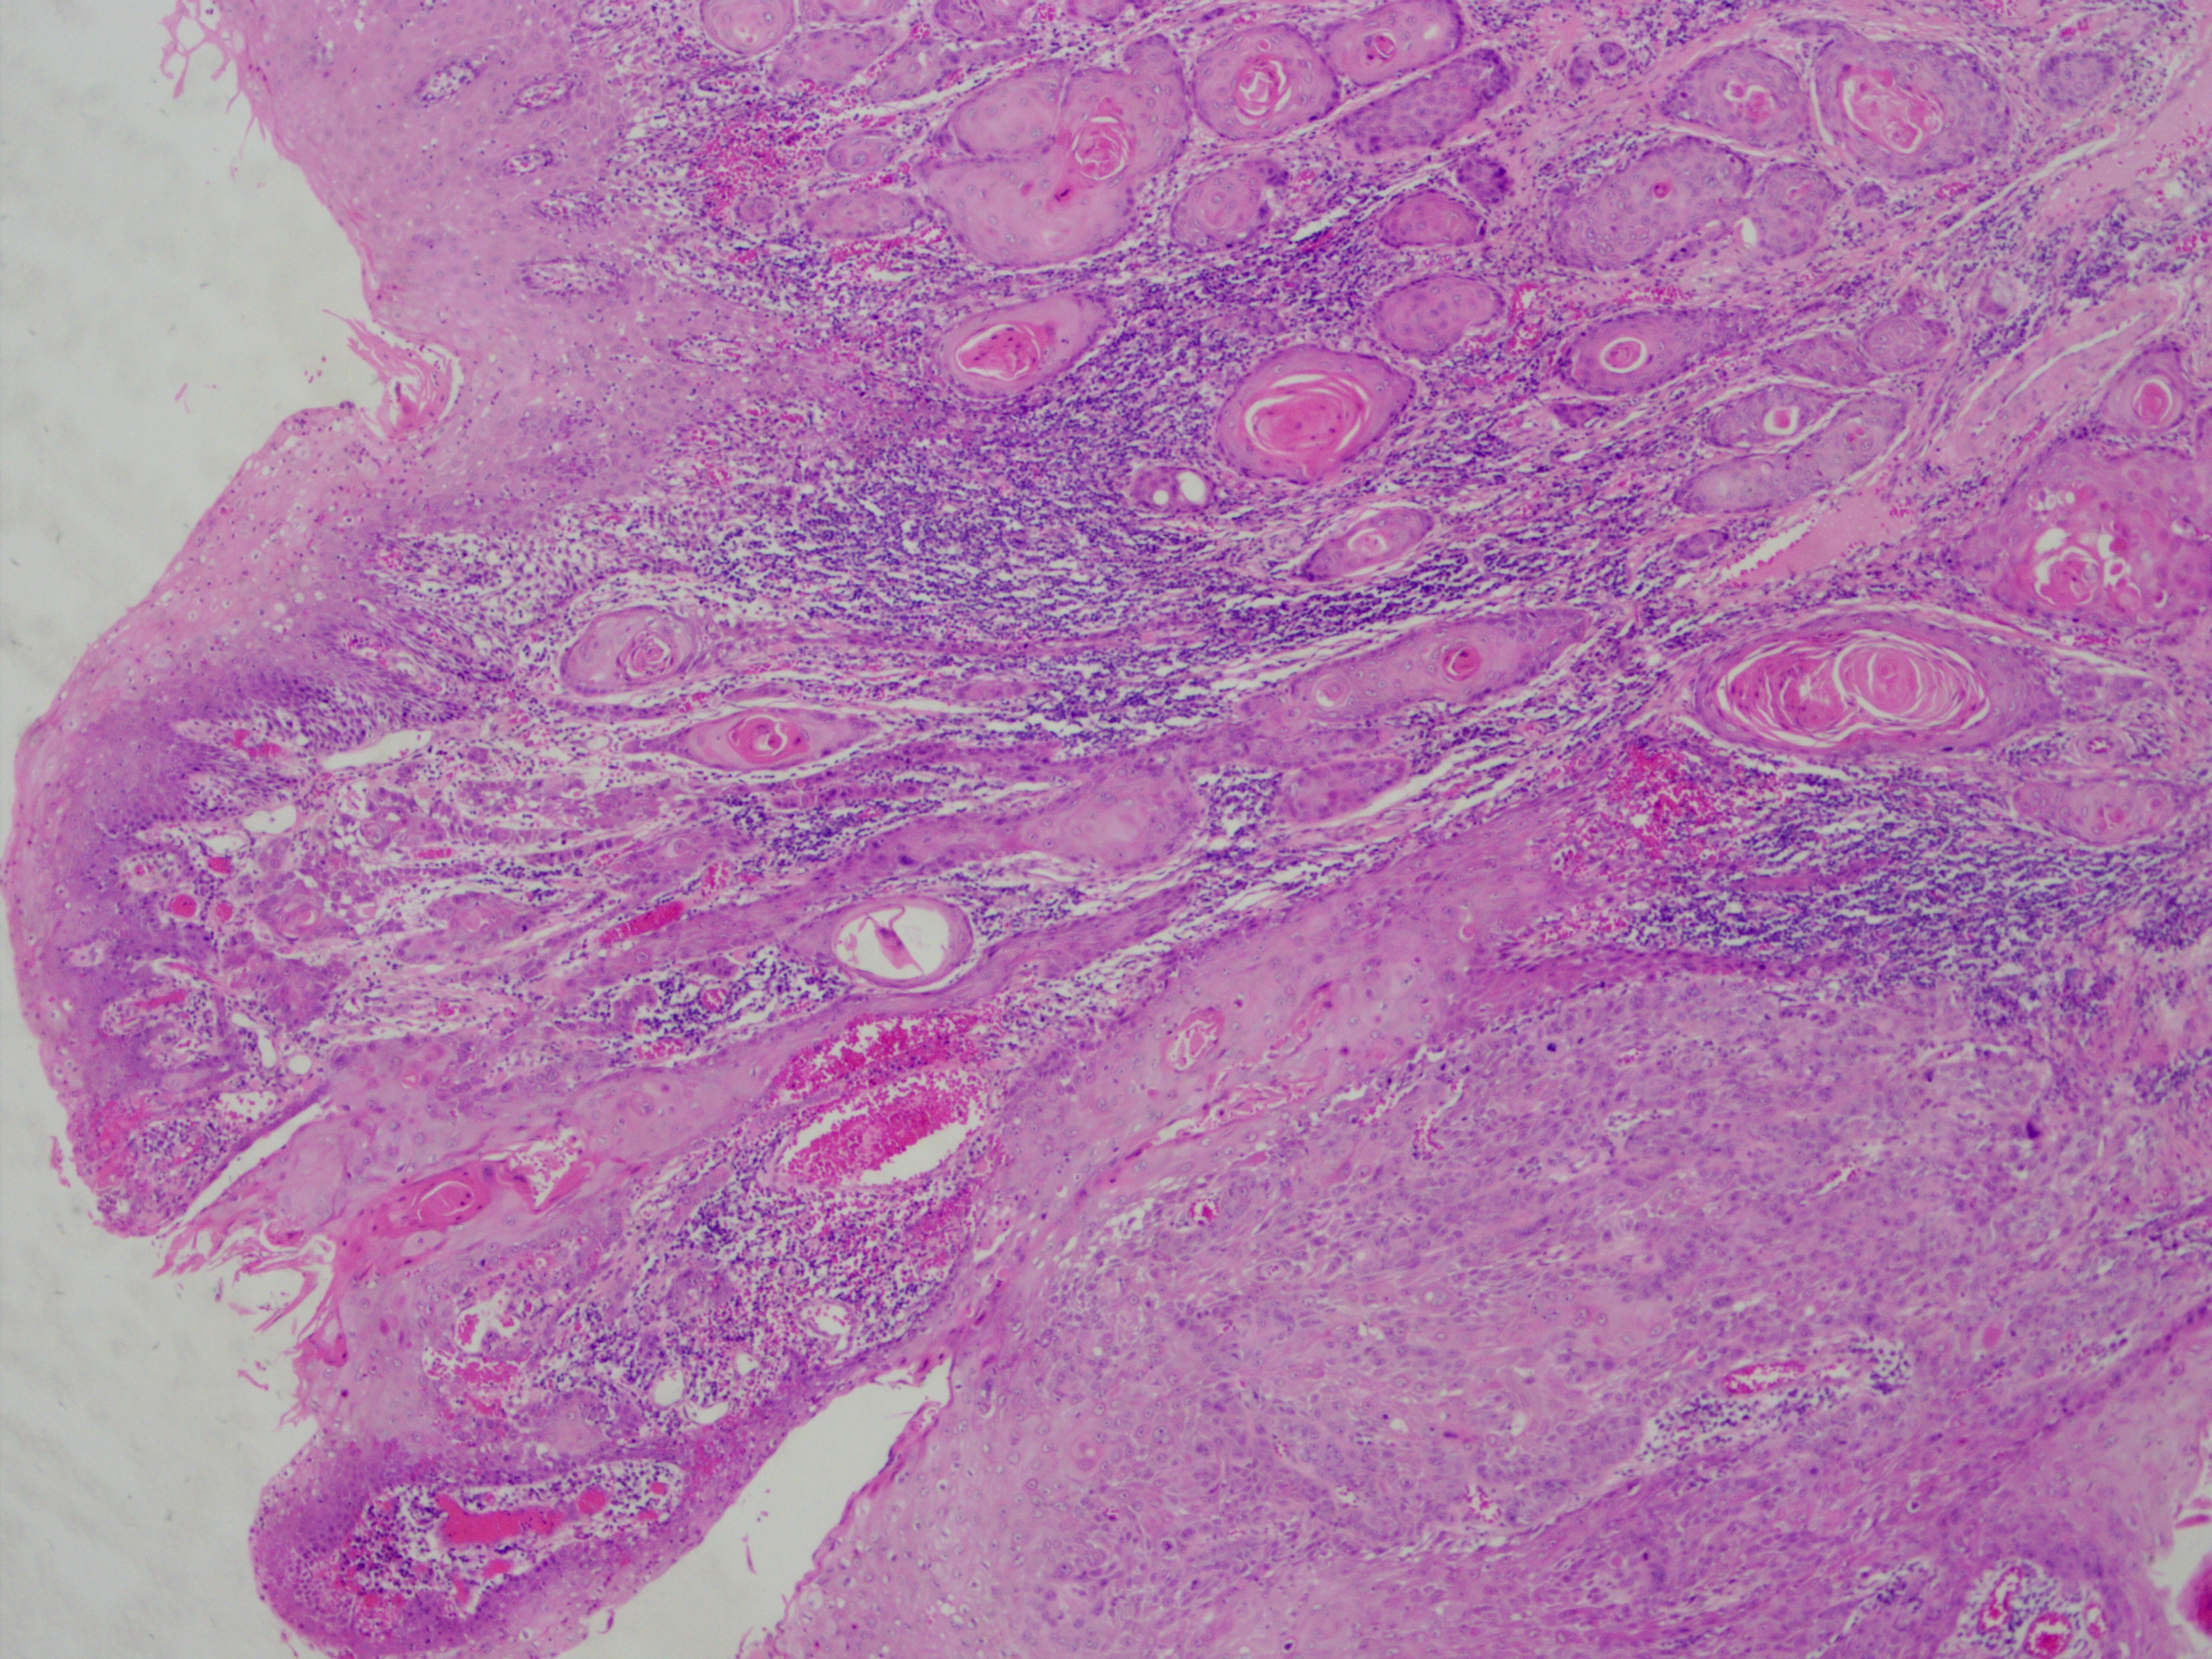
View 1: ×40.
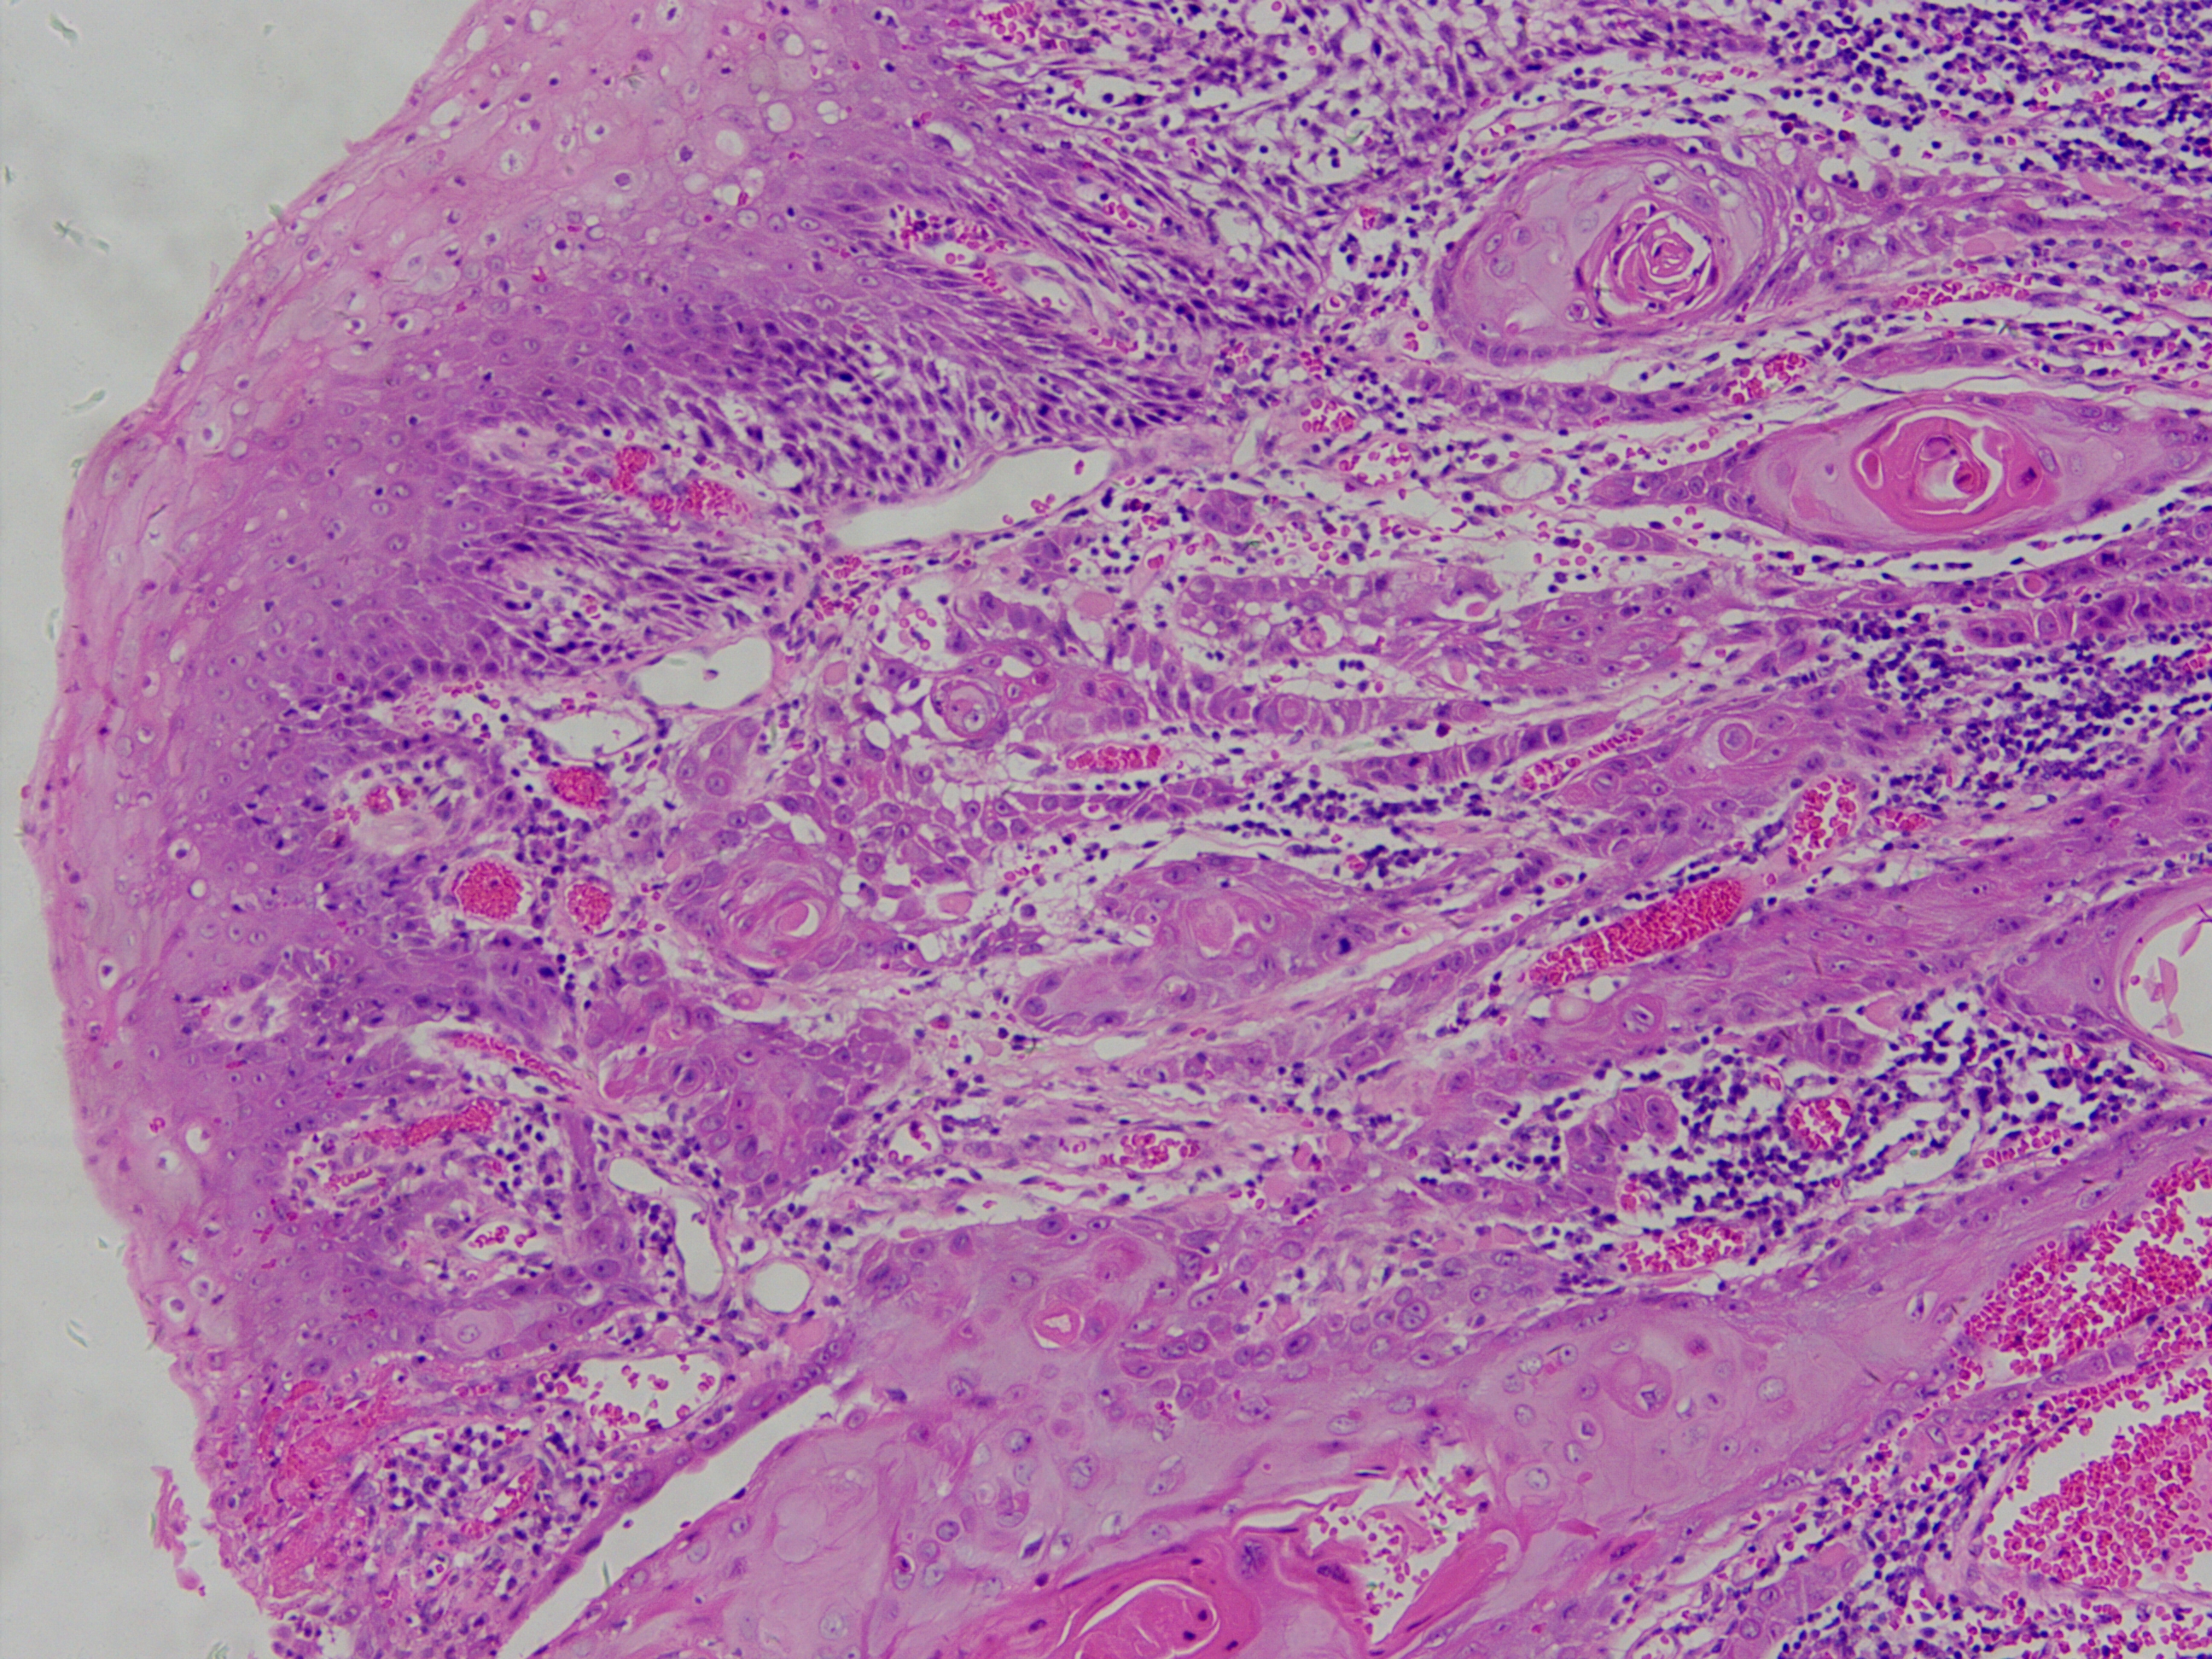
View 2: ×100.
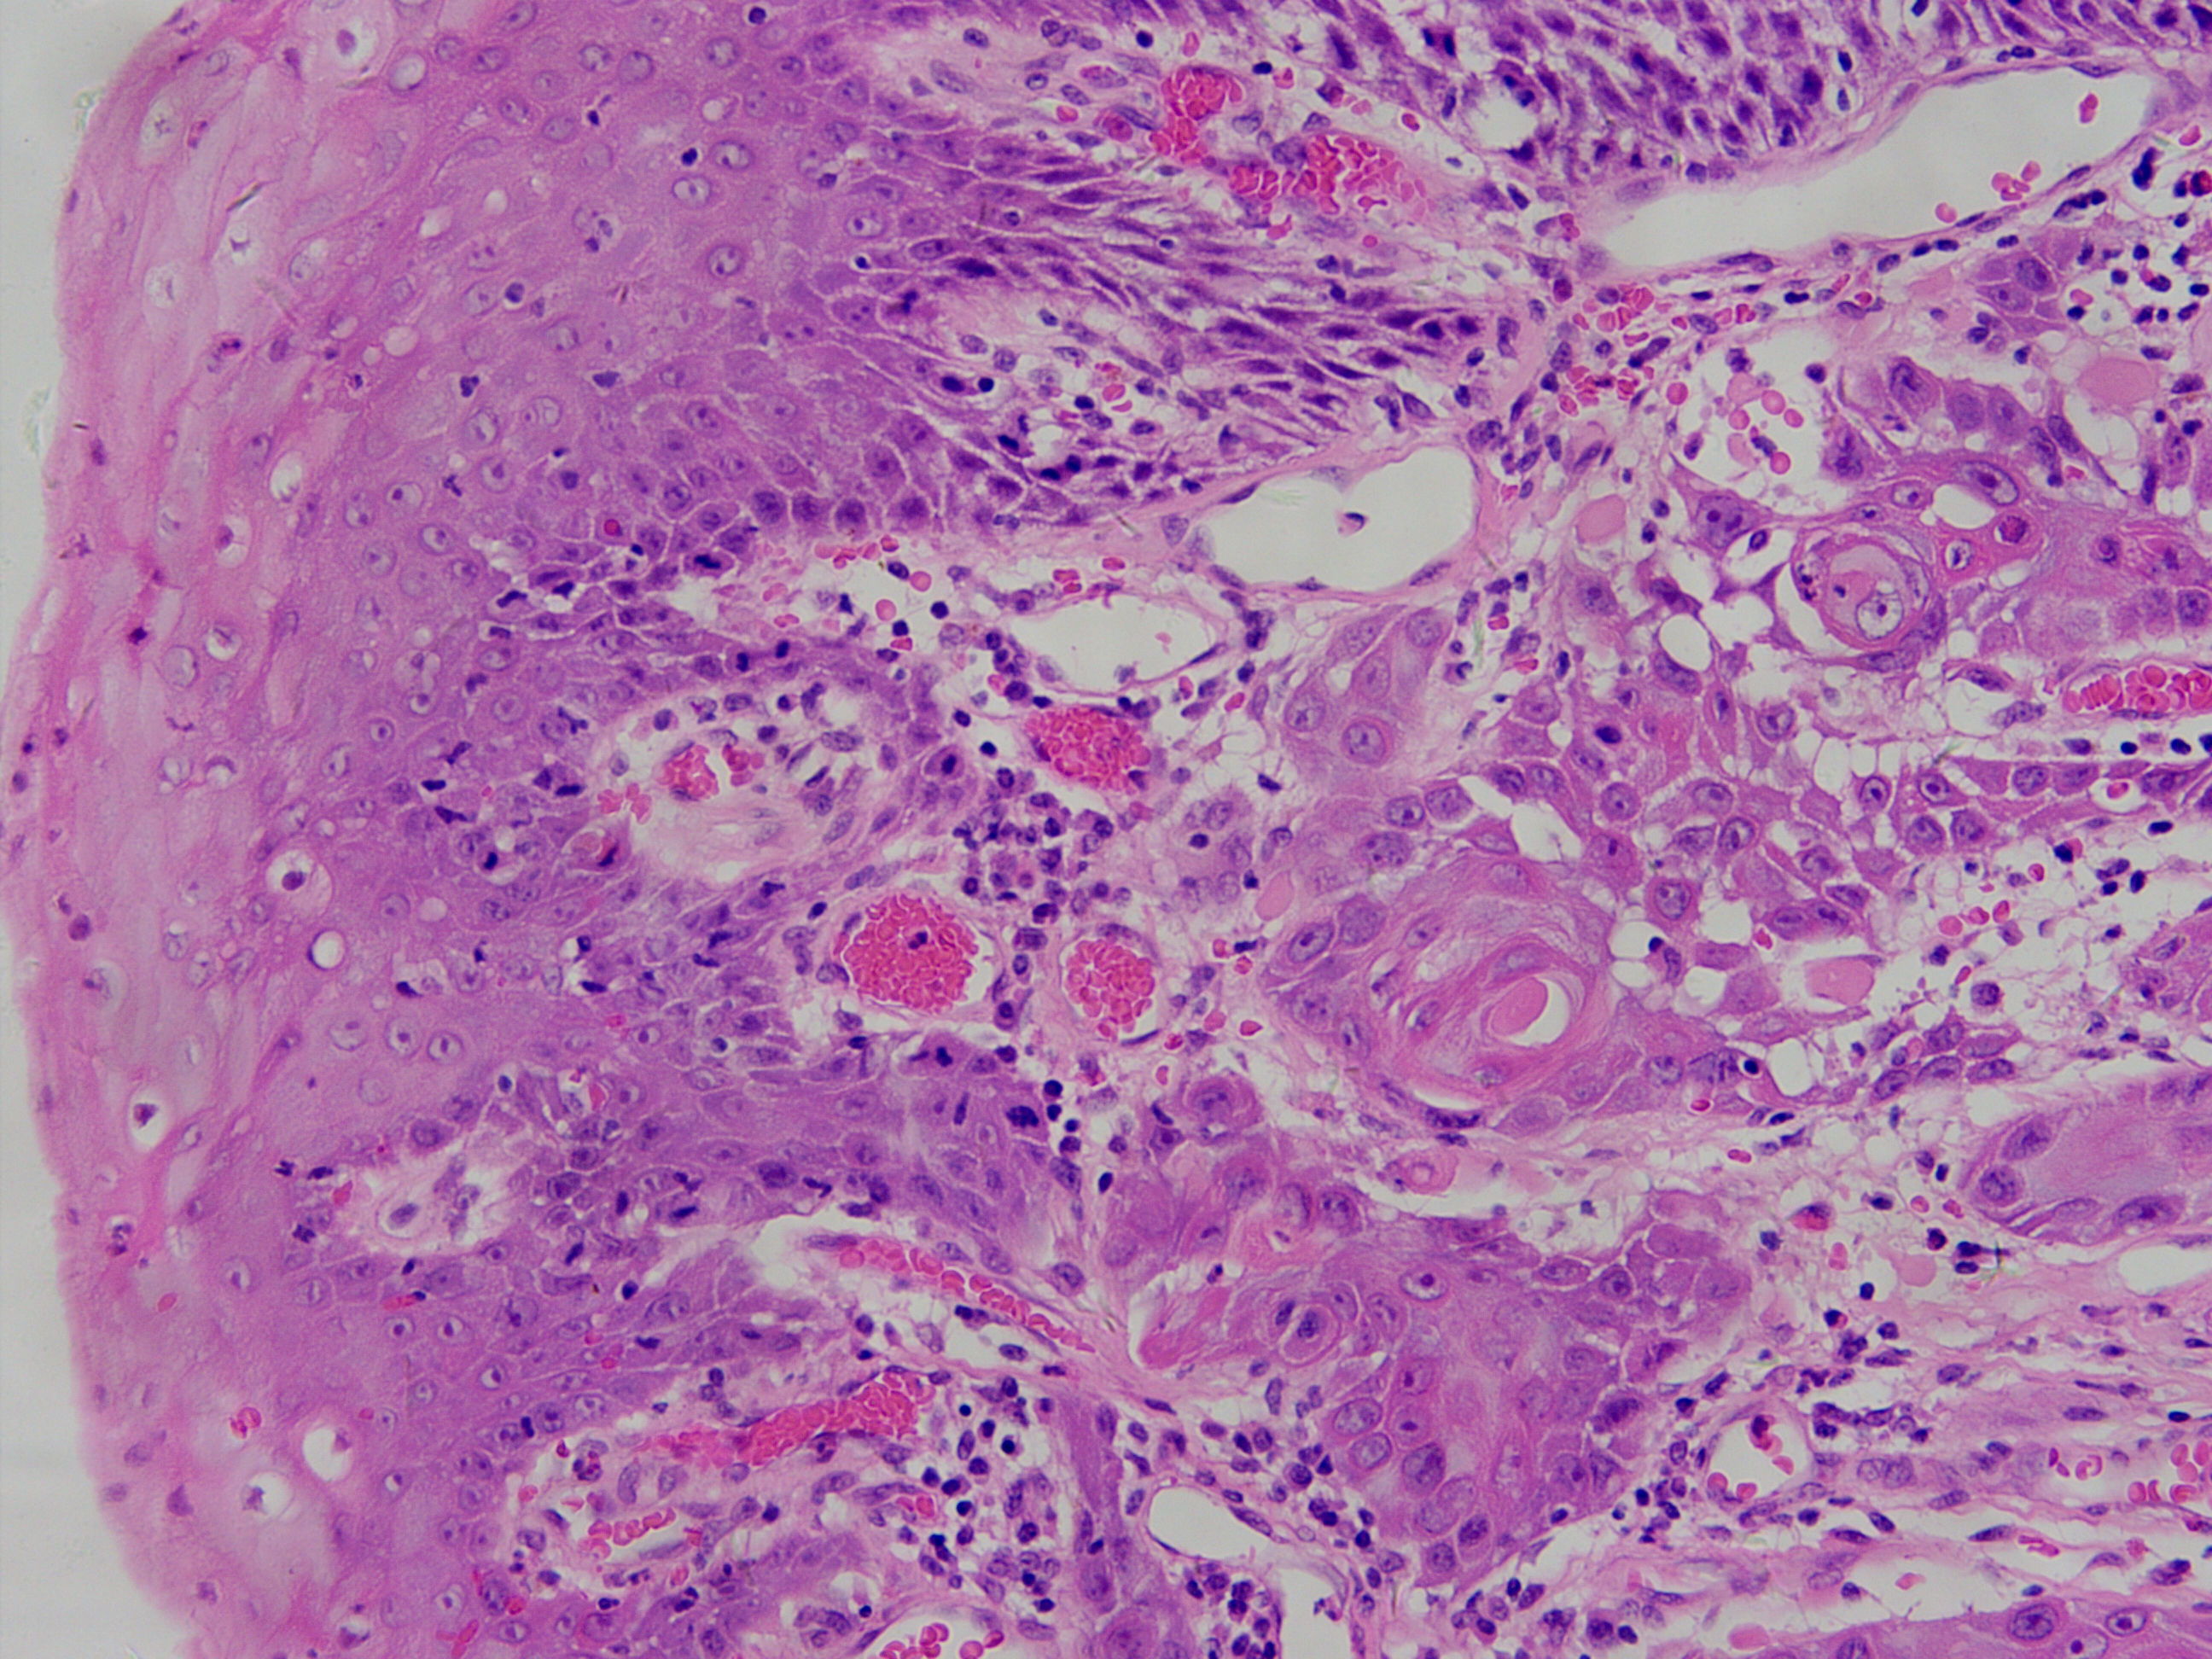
View 3: ×200.
Formalin-fixed, paraffin-embedded tissue from the gingiva or jaw, stained with H&E; three microscope photos from the tumor.
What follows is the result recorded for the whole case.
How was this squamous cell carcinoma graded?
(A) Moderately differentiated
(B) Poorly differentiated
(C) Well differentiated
Well differentiated (option C).